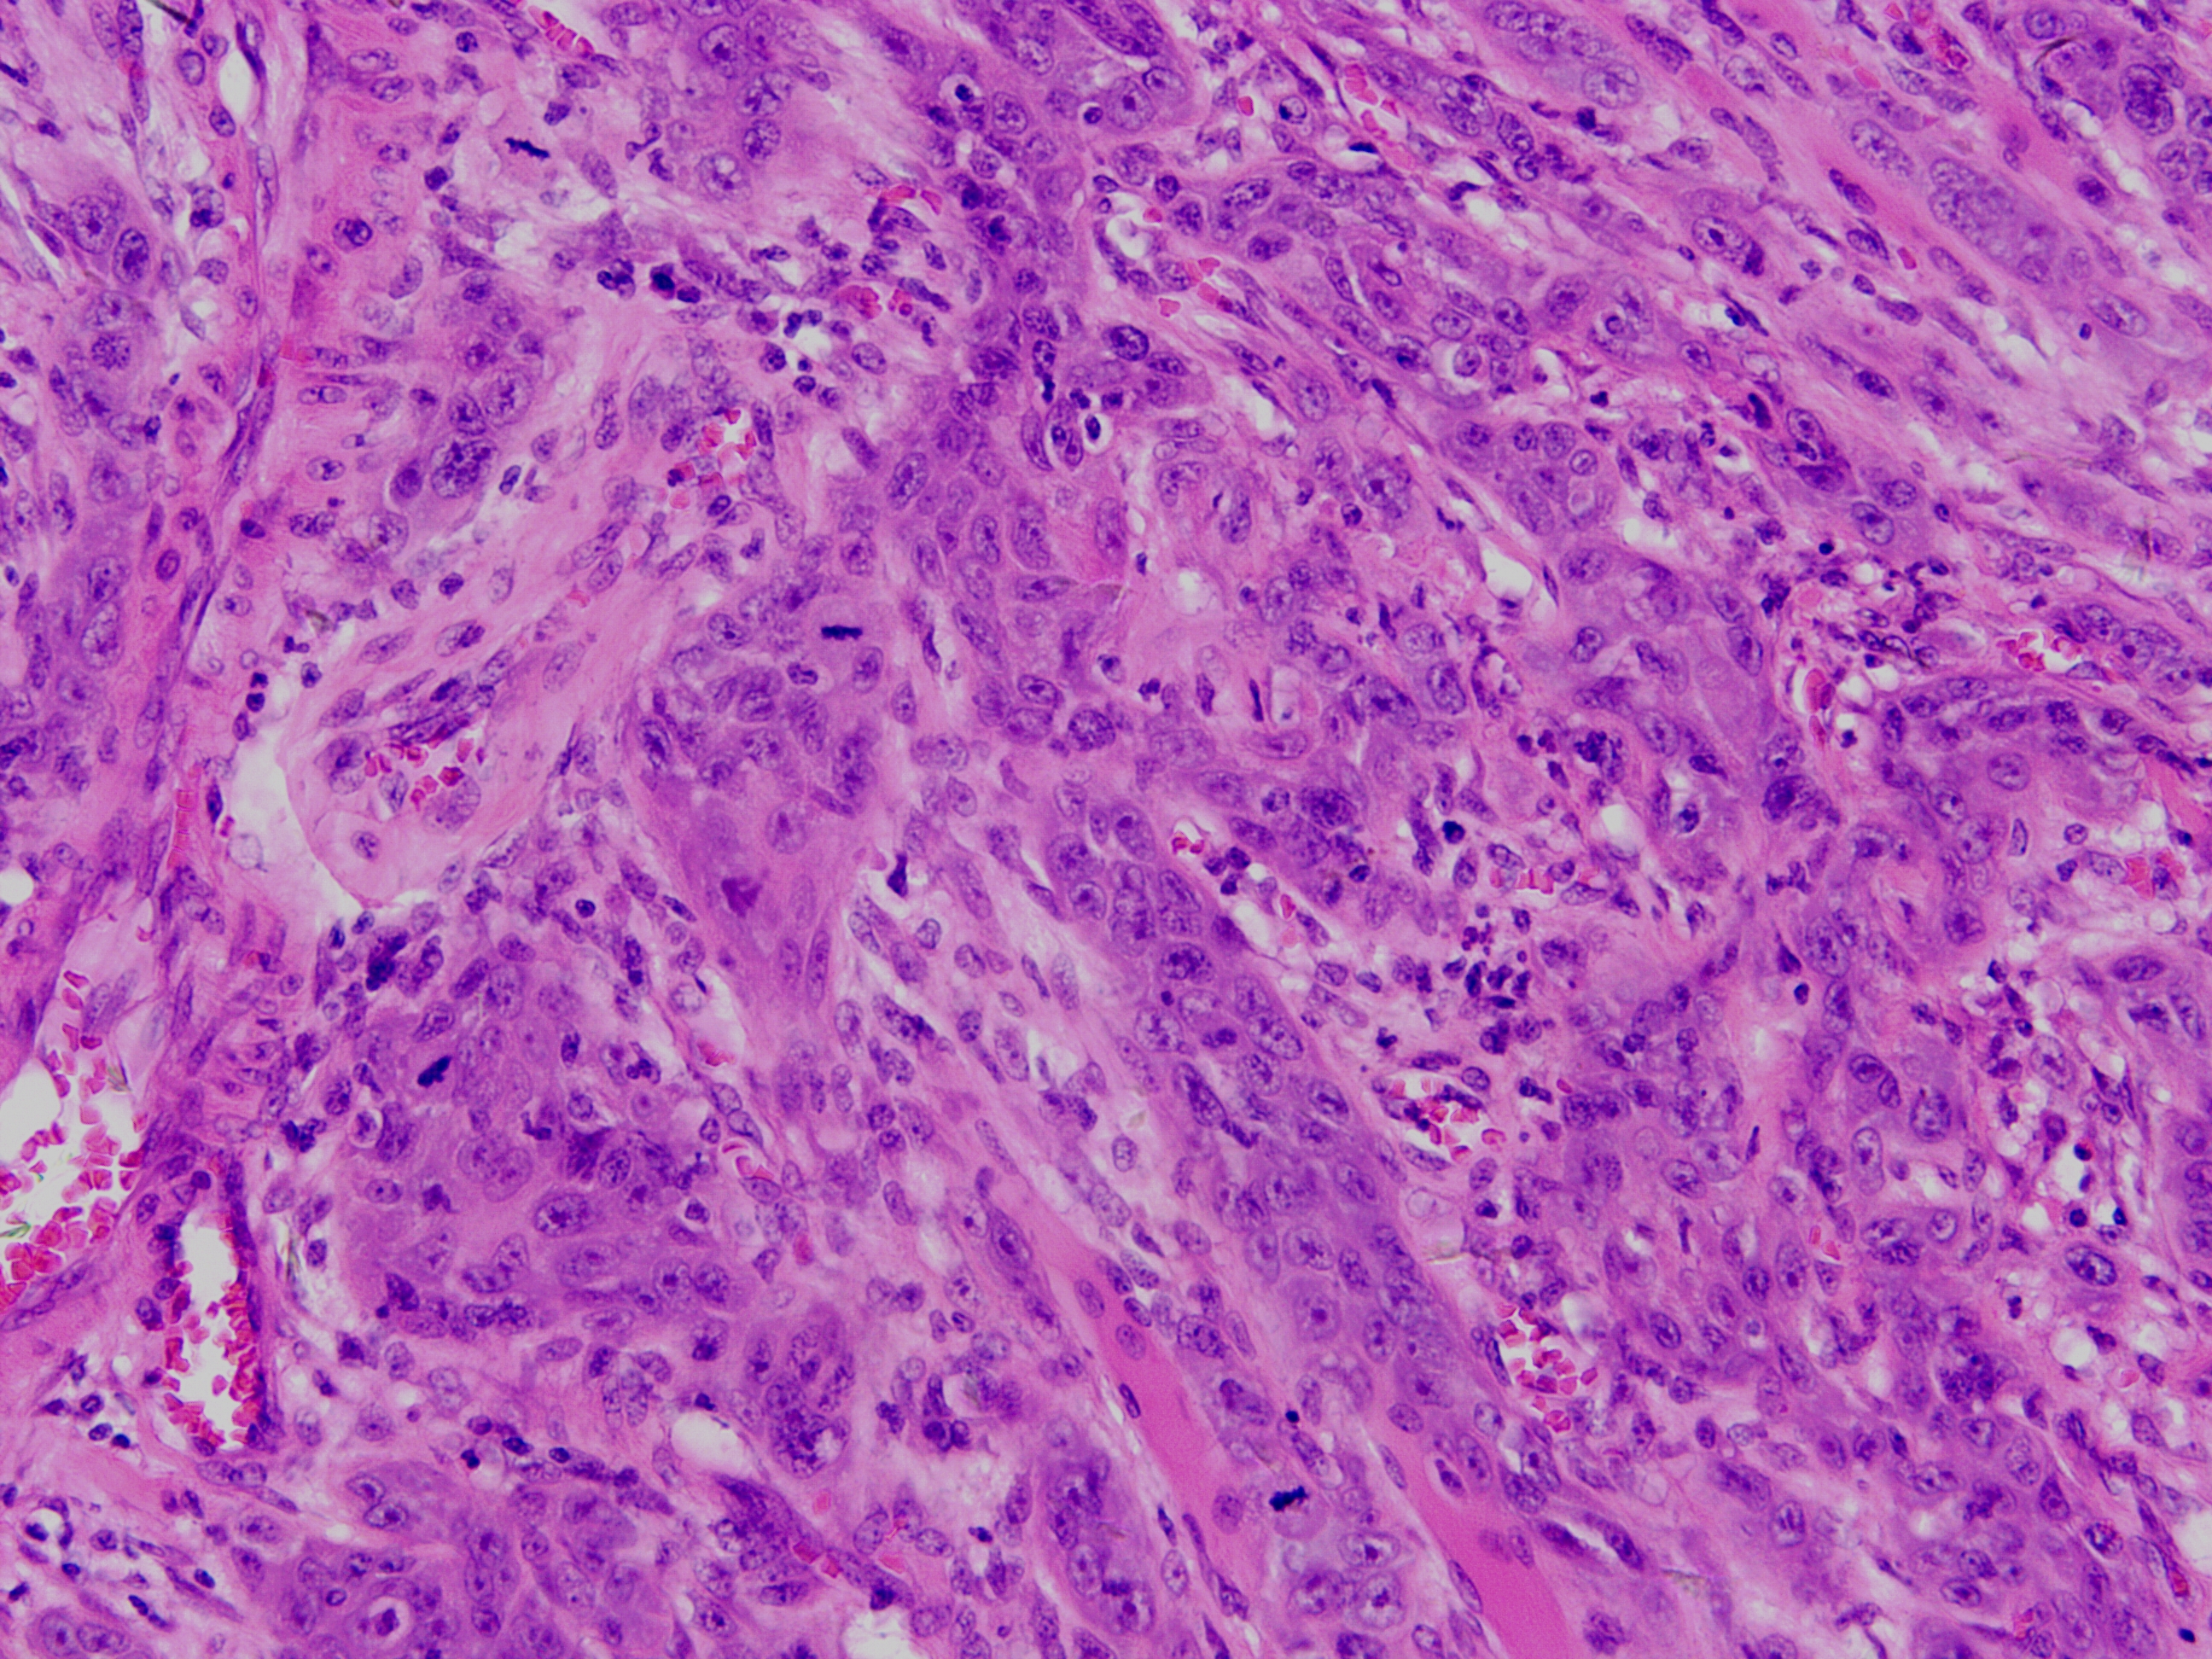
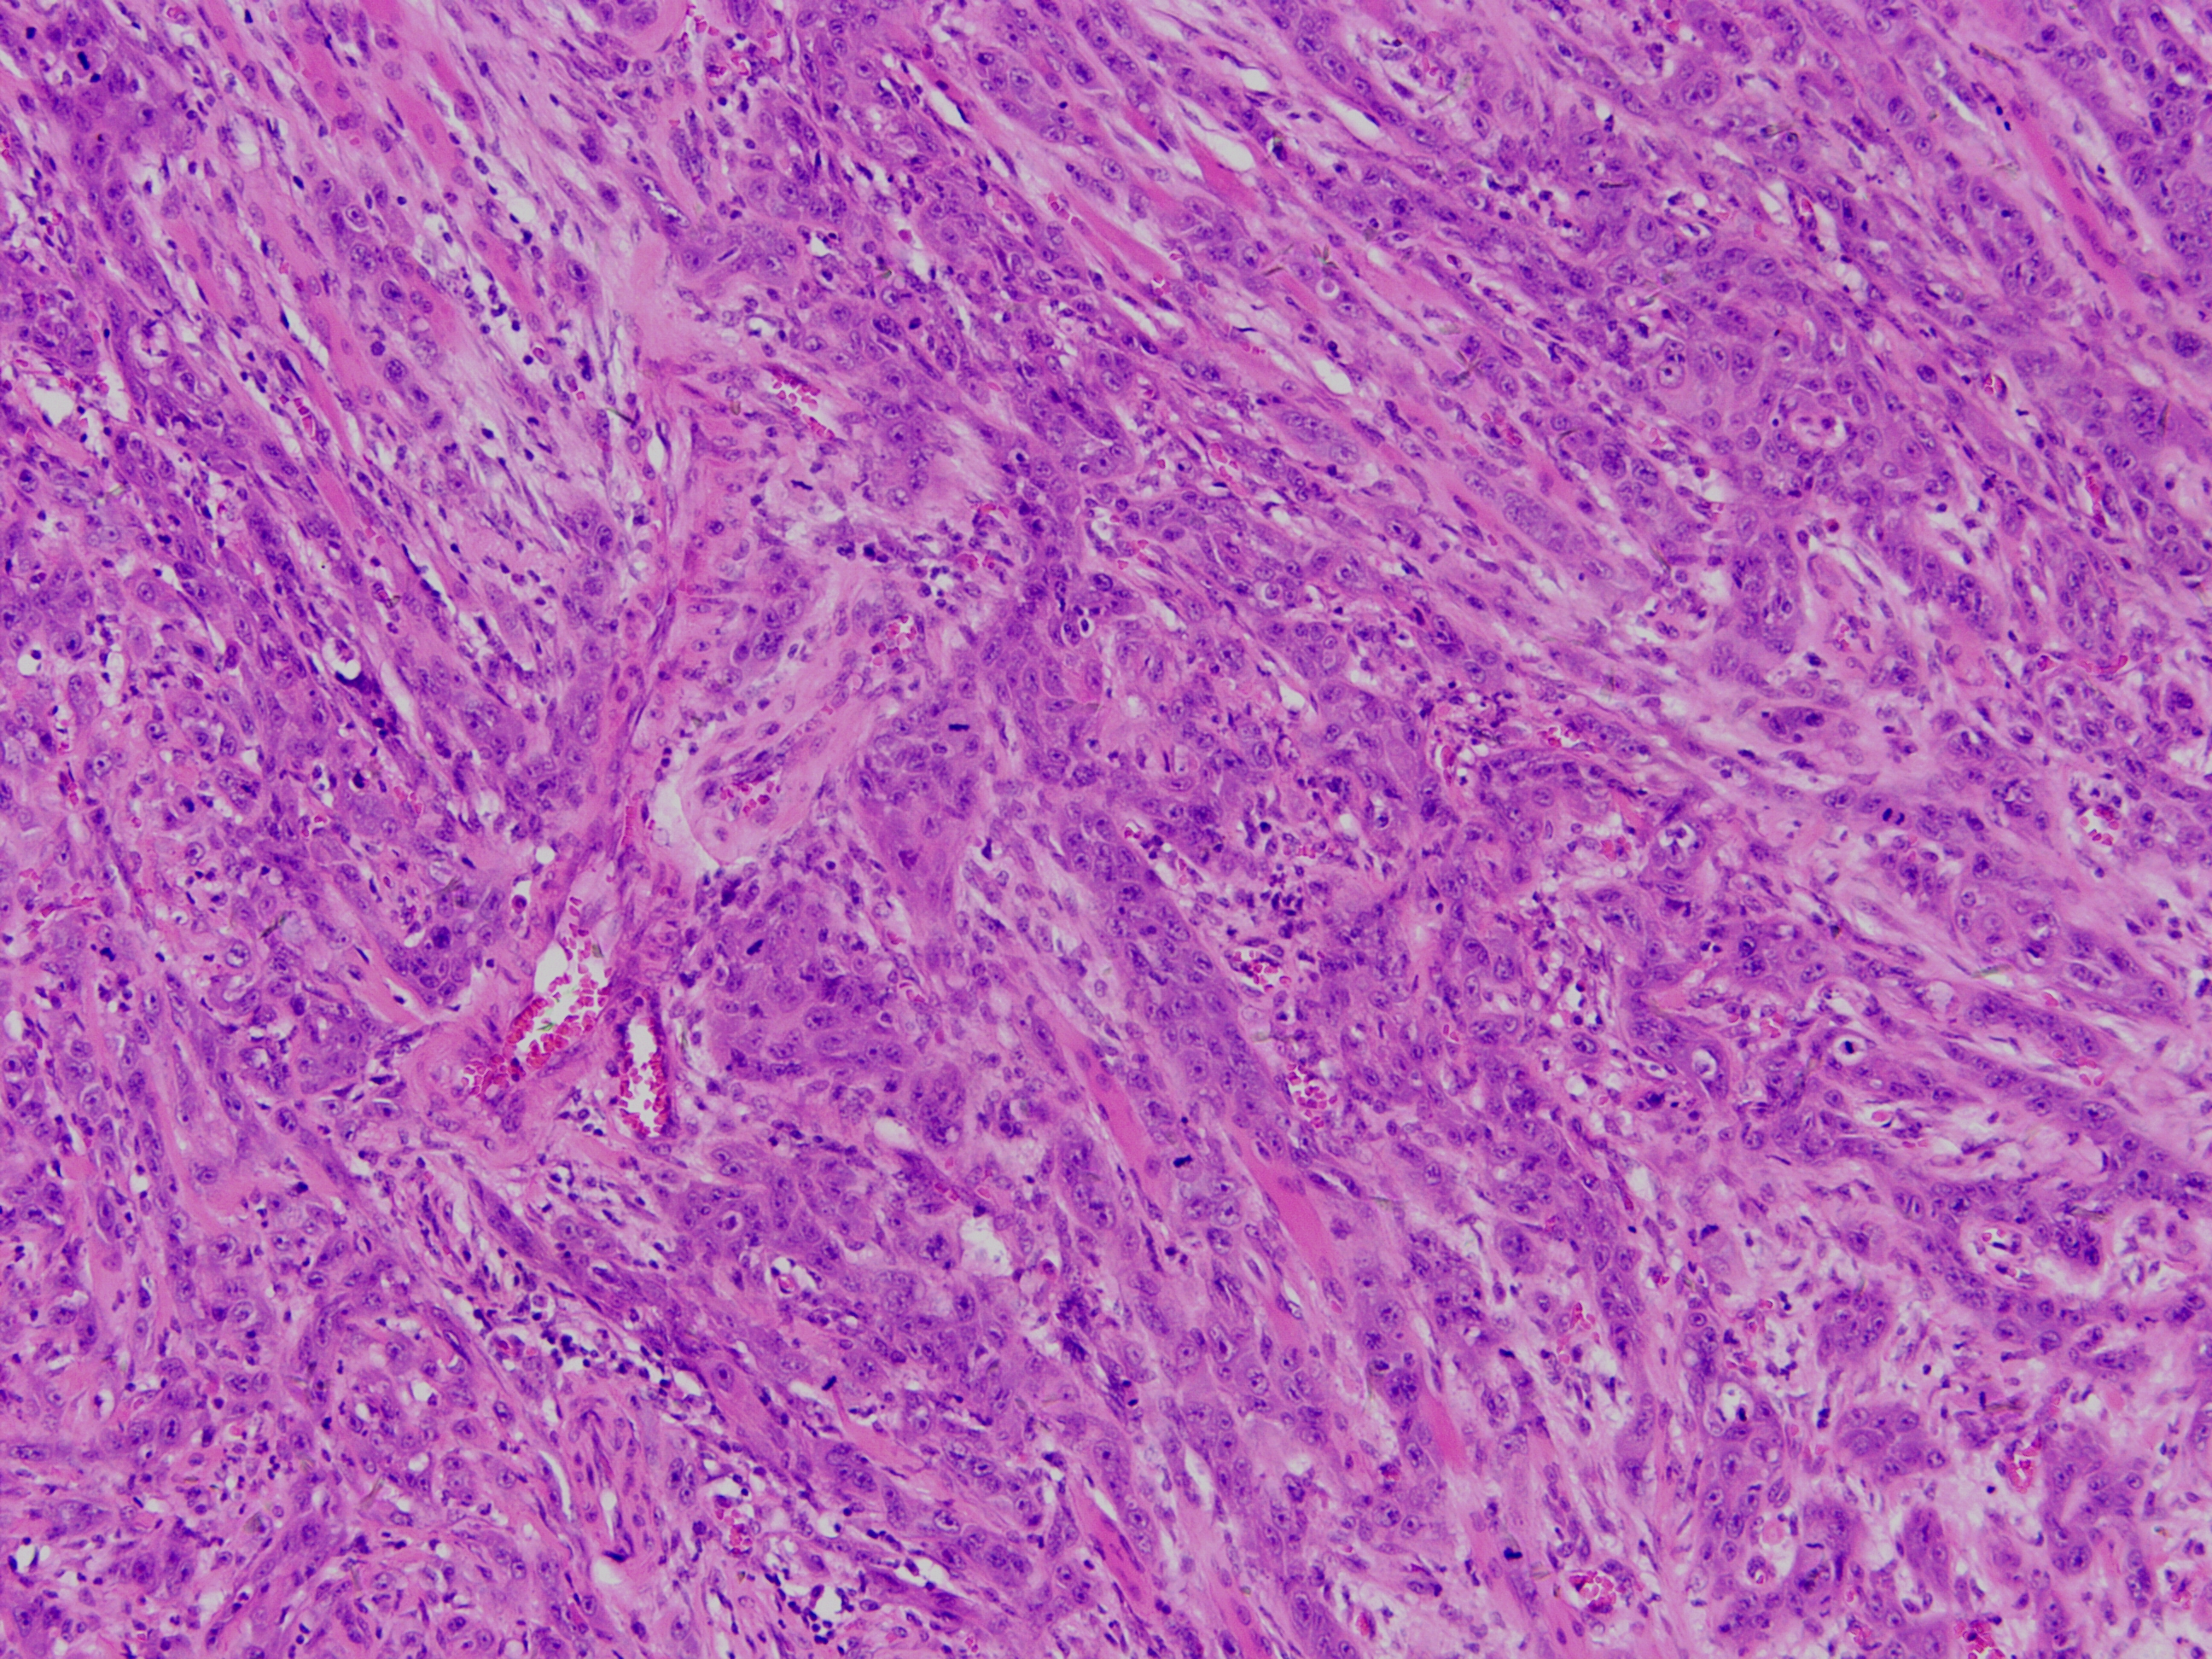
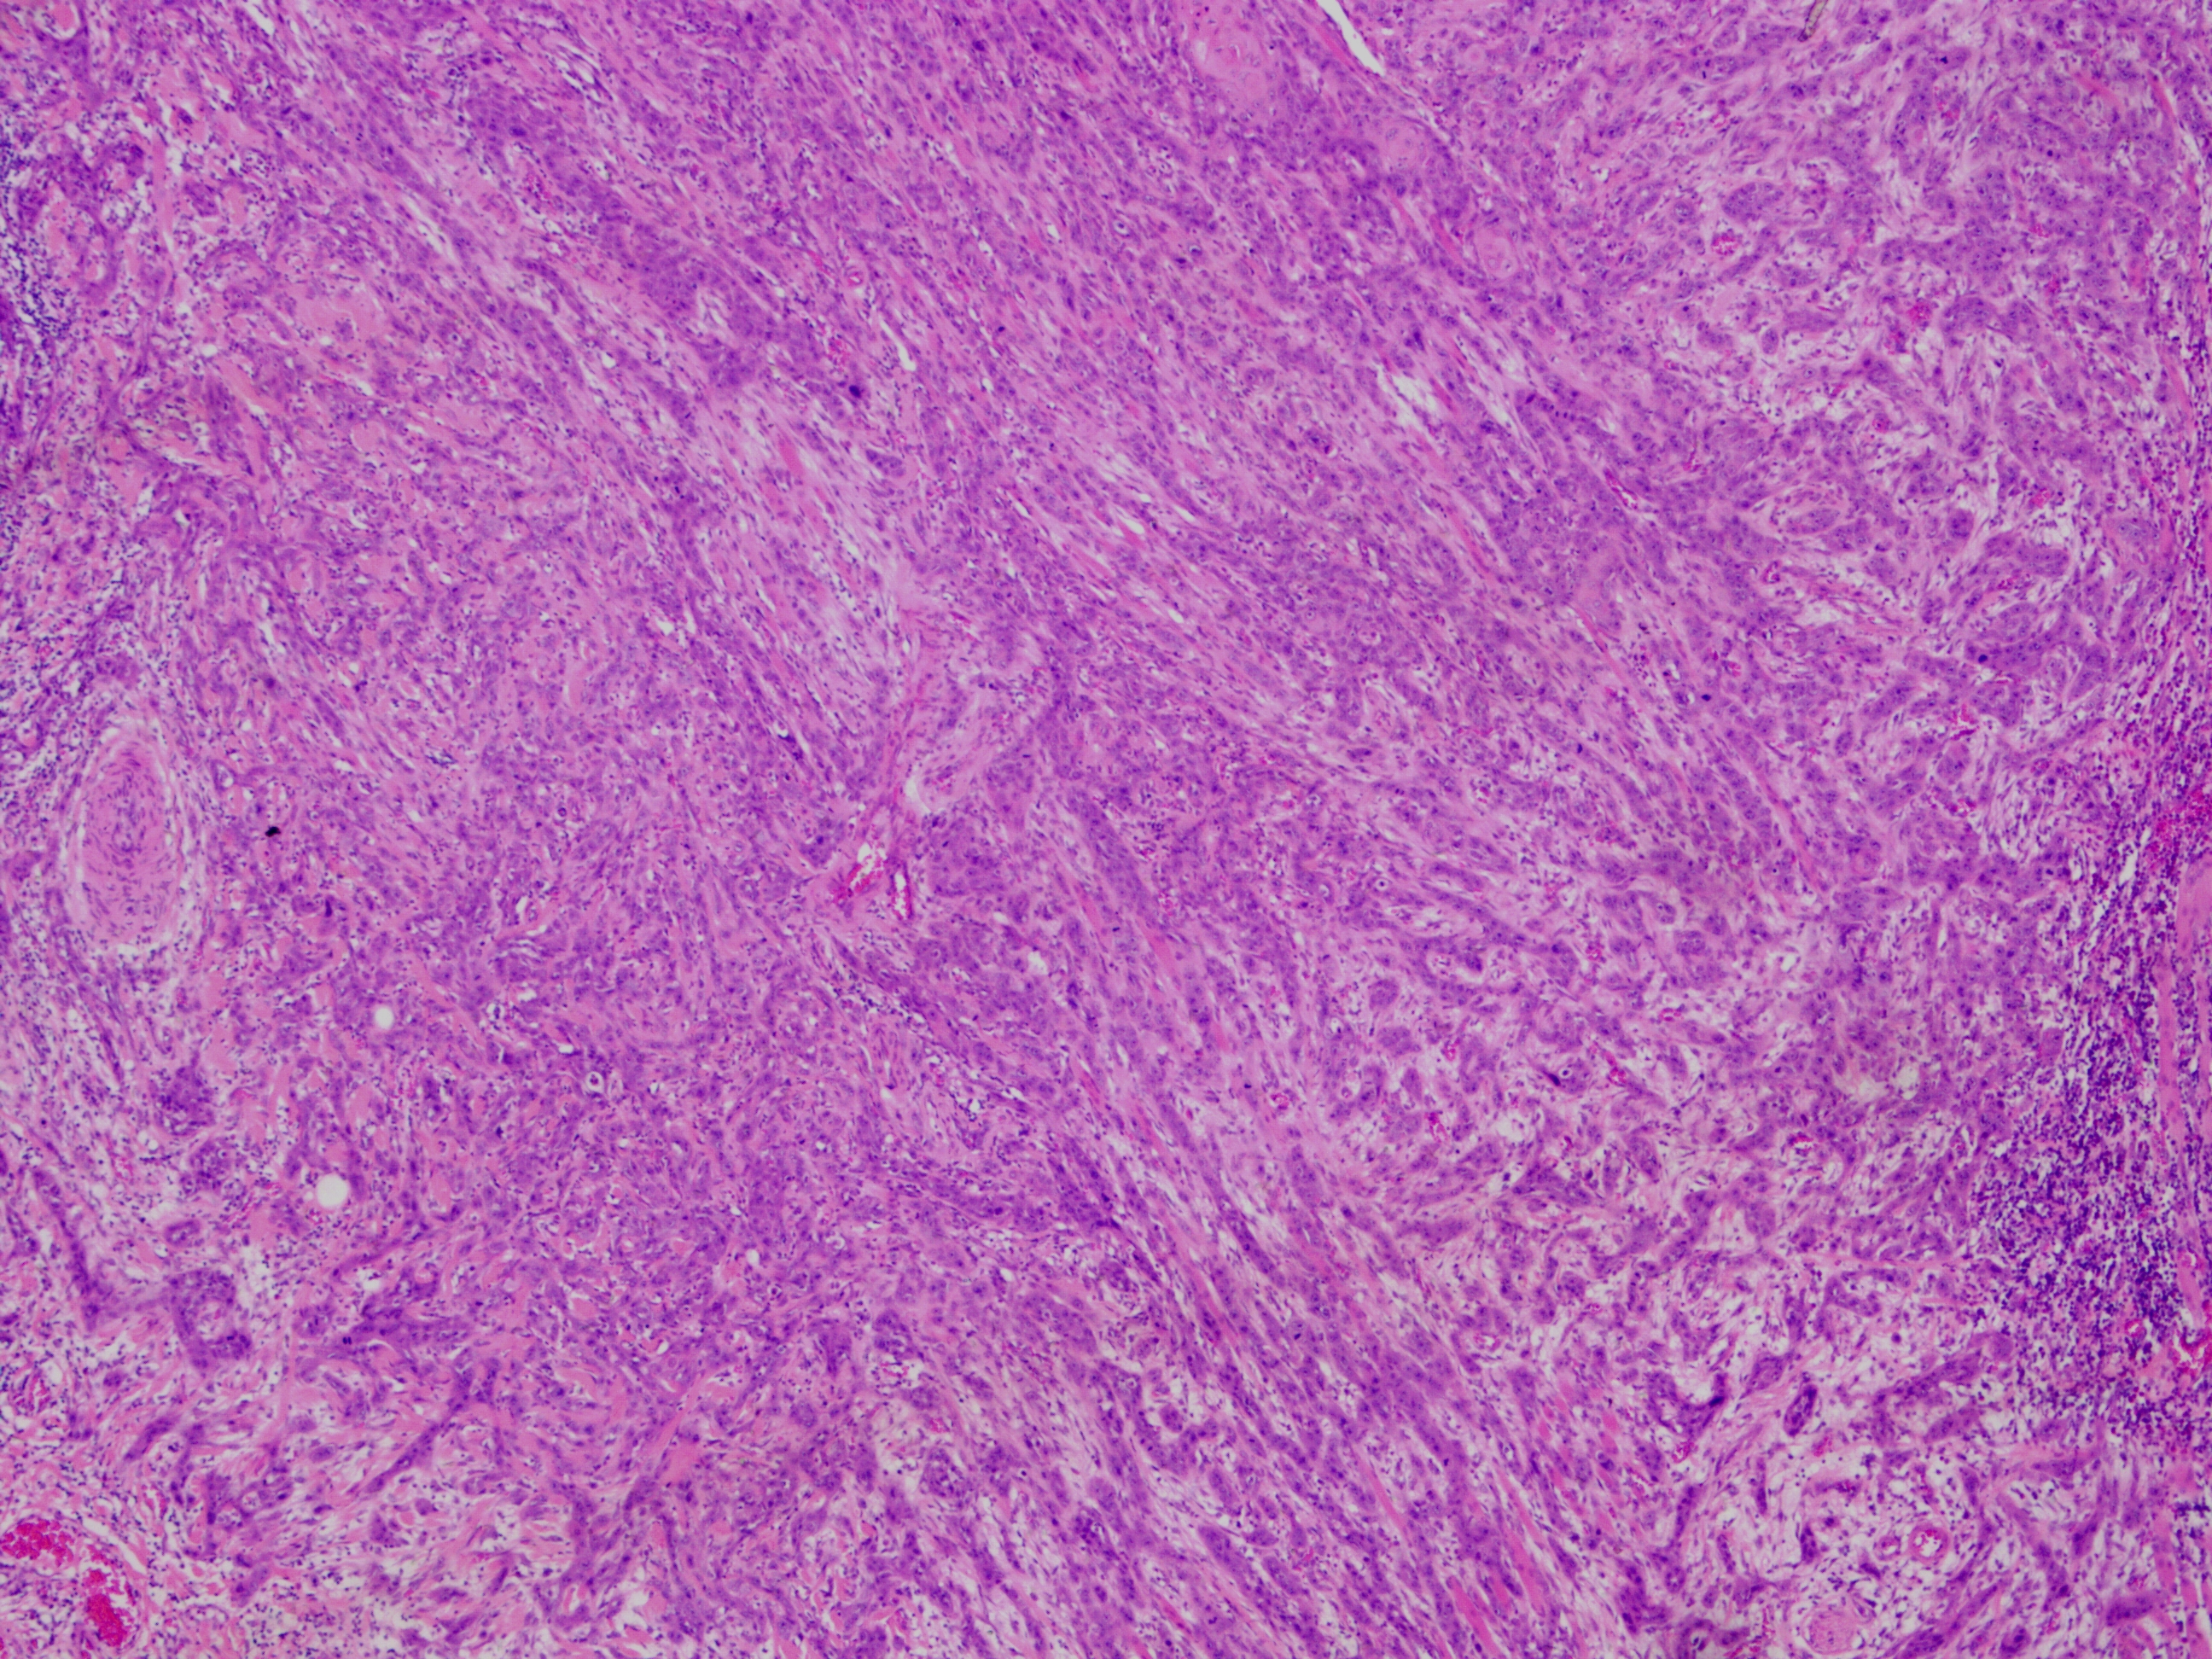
Hematoxylin and eosin section from the inner cheek, with the tumor core photographed through the microscope at original magnifications of x200, x100 and x40, in that order.
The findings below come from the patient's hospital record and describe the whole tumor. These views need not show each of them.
The diagnosis is squamous cell carcinoma (SCC), moderately differentiated. Recorded findings include metastasis to head and neck lymph nodes. The record shows no perineural invasion or vascular invasion. The record gives the surgical margin as negative.